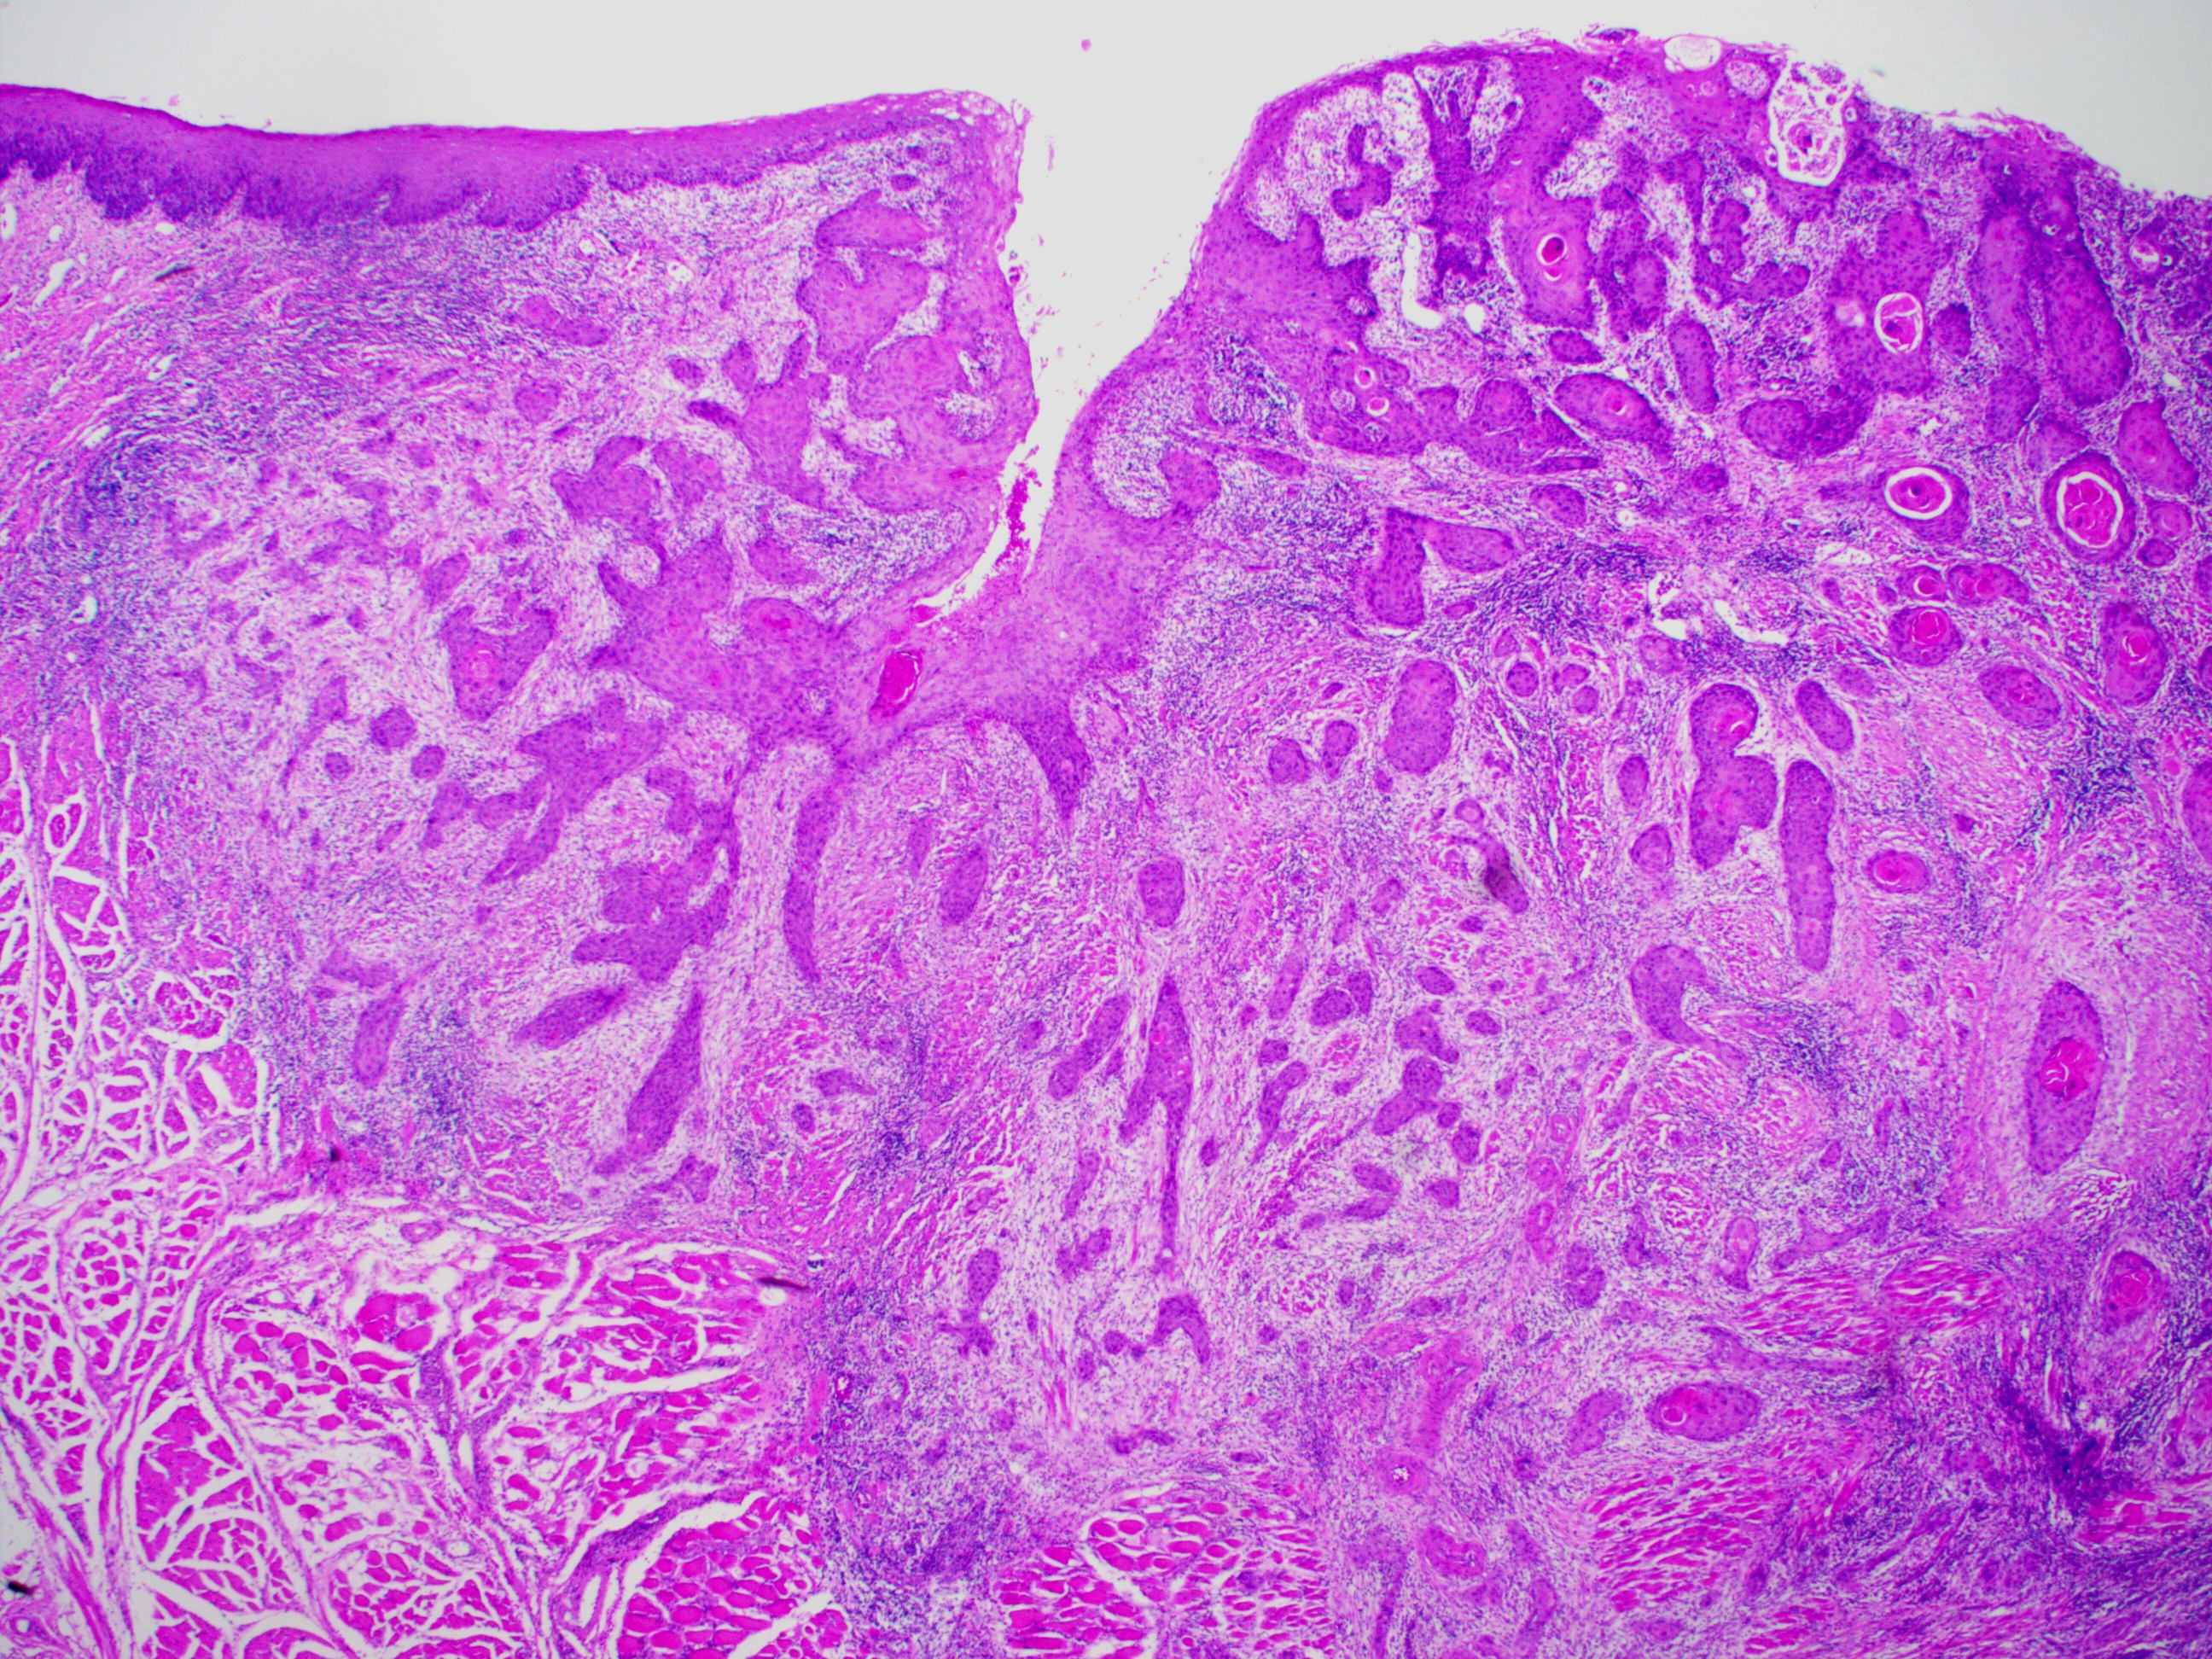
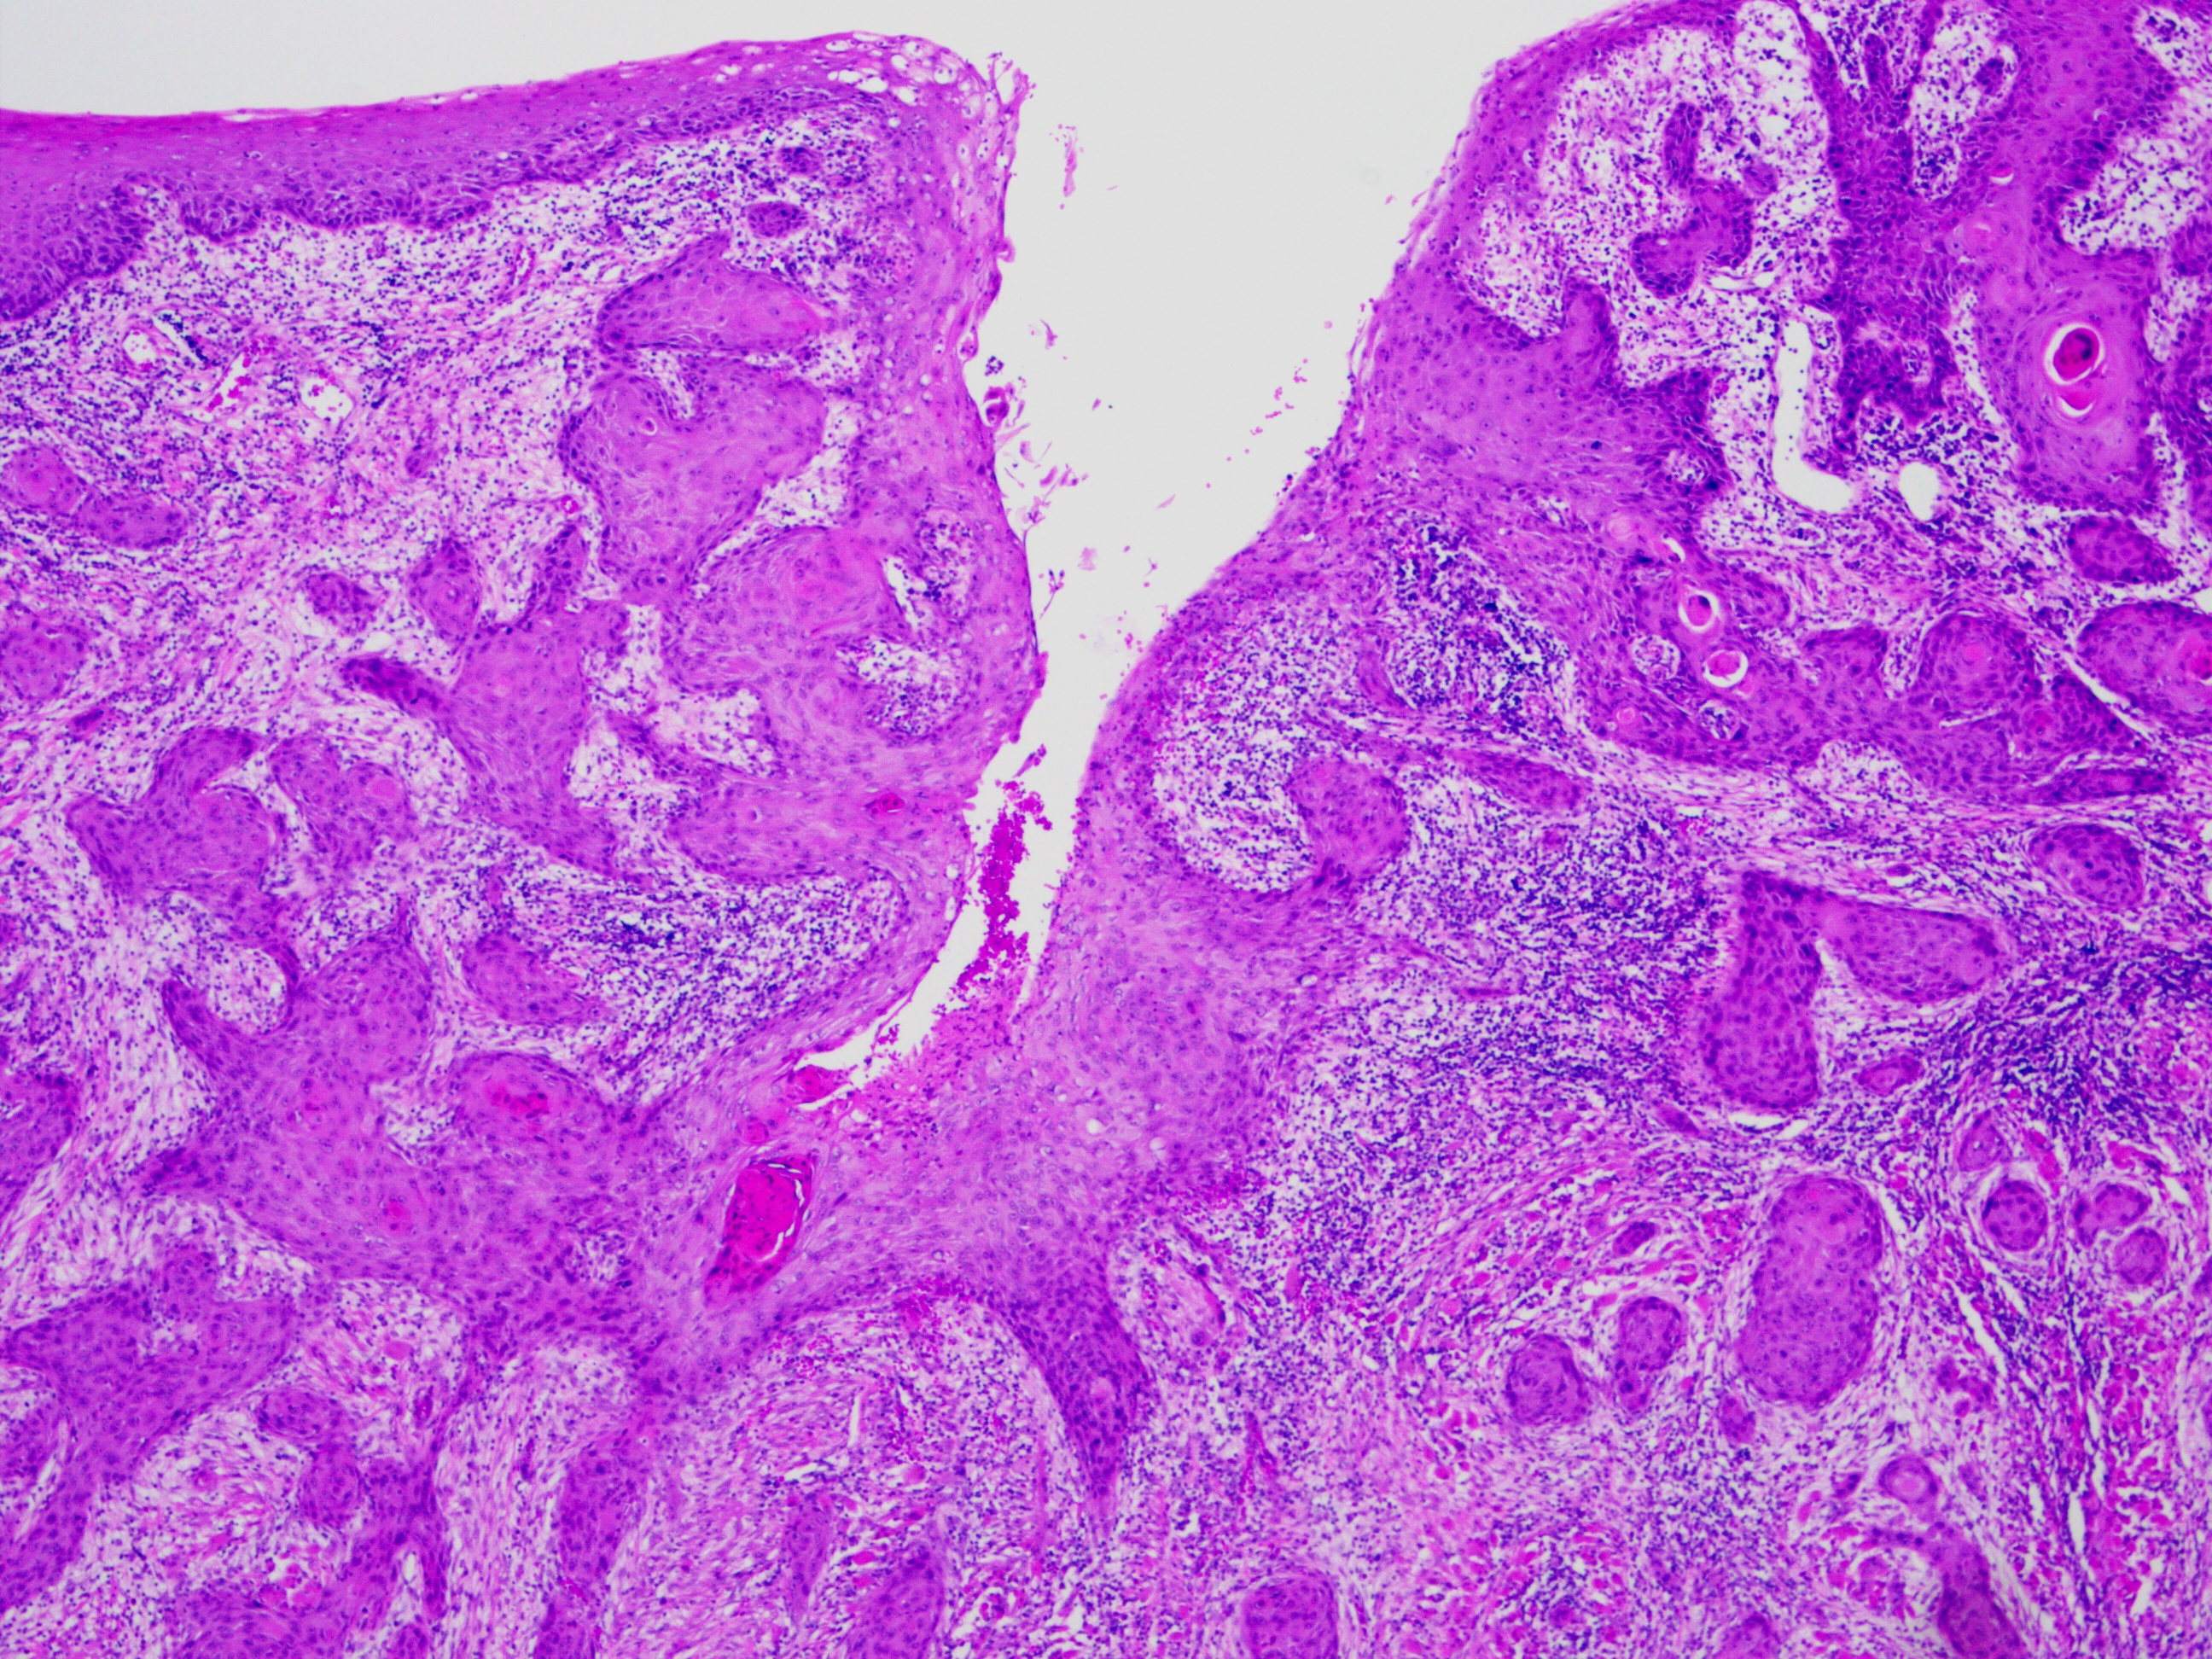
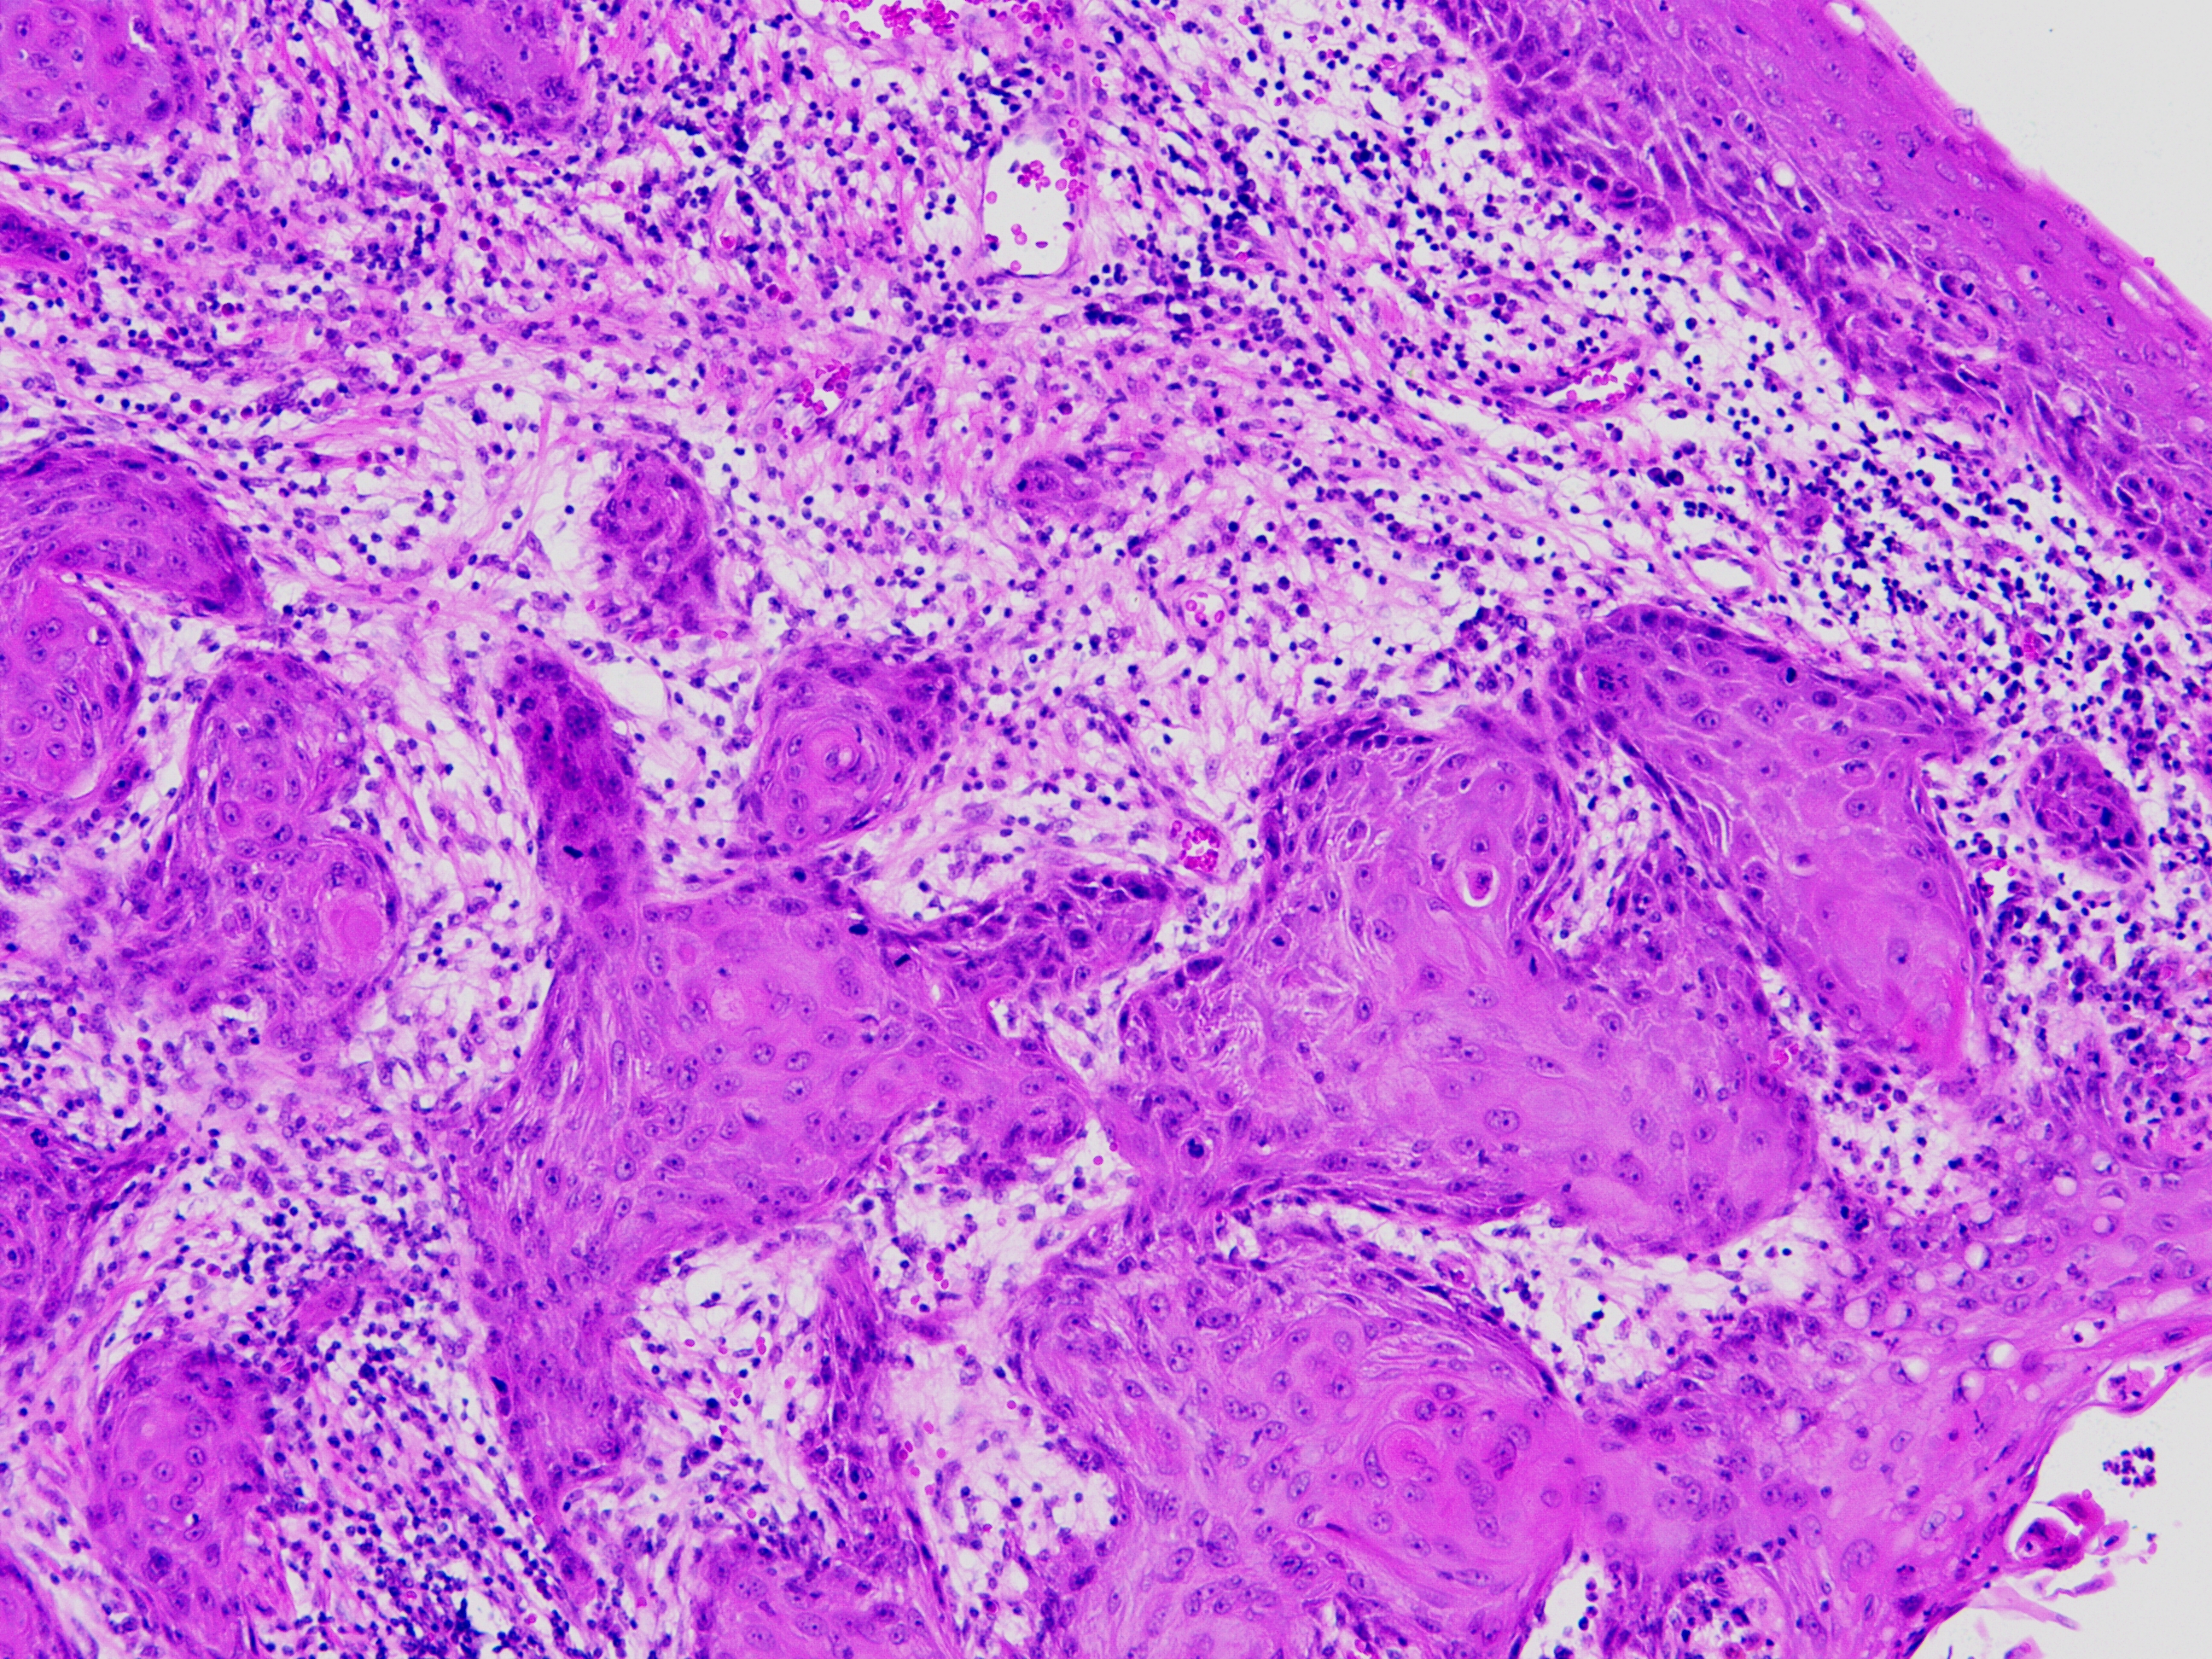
Histology of a lesion of the tongue (H&E). The pathologist photographed the tumor at ×20, ×40 and ×100, in that order.
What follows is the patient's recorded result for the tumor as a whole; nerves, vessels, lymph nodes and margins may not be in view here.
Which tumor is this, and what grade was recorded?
Moderately differentiated oral squamous cell carcinoma.
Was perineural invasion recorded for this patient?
No, none was recorded.
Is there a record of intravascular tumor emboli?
No.
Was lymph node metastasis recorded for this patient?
Yes, this was recorded.
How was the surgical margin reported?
Negative.